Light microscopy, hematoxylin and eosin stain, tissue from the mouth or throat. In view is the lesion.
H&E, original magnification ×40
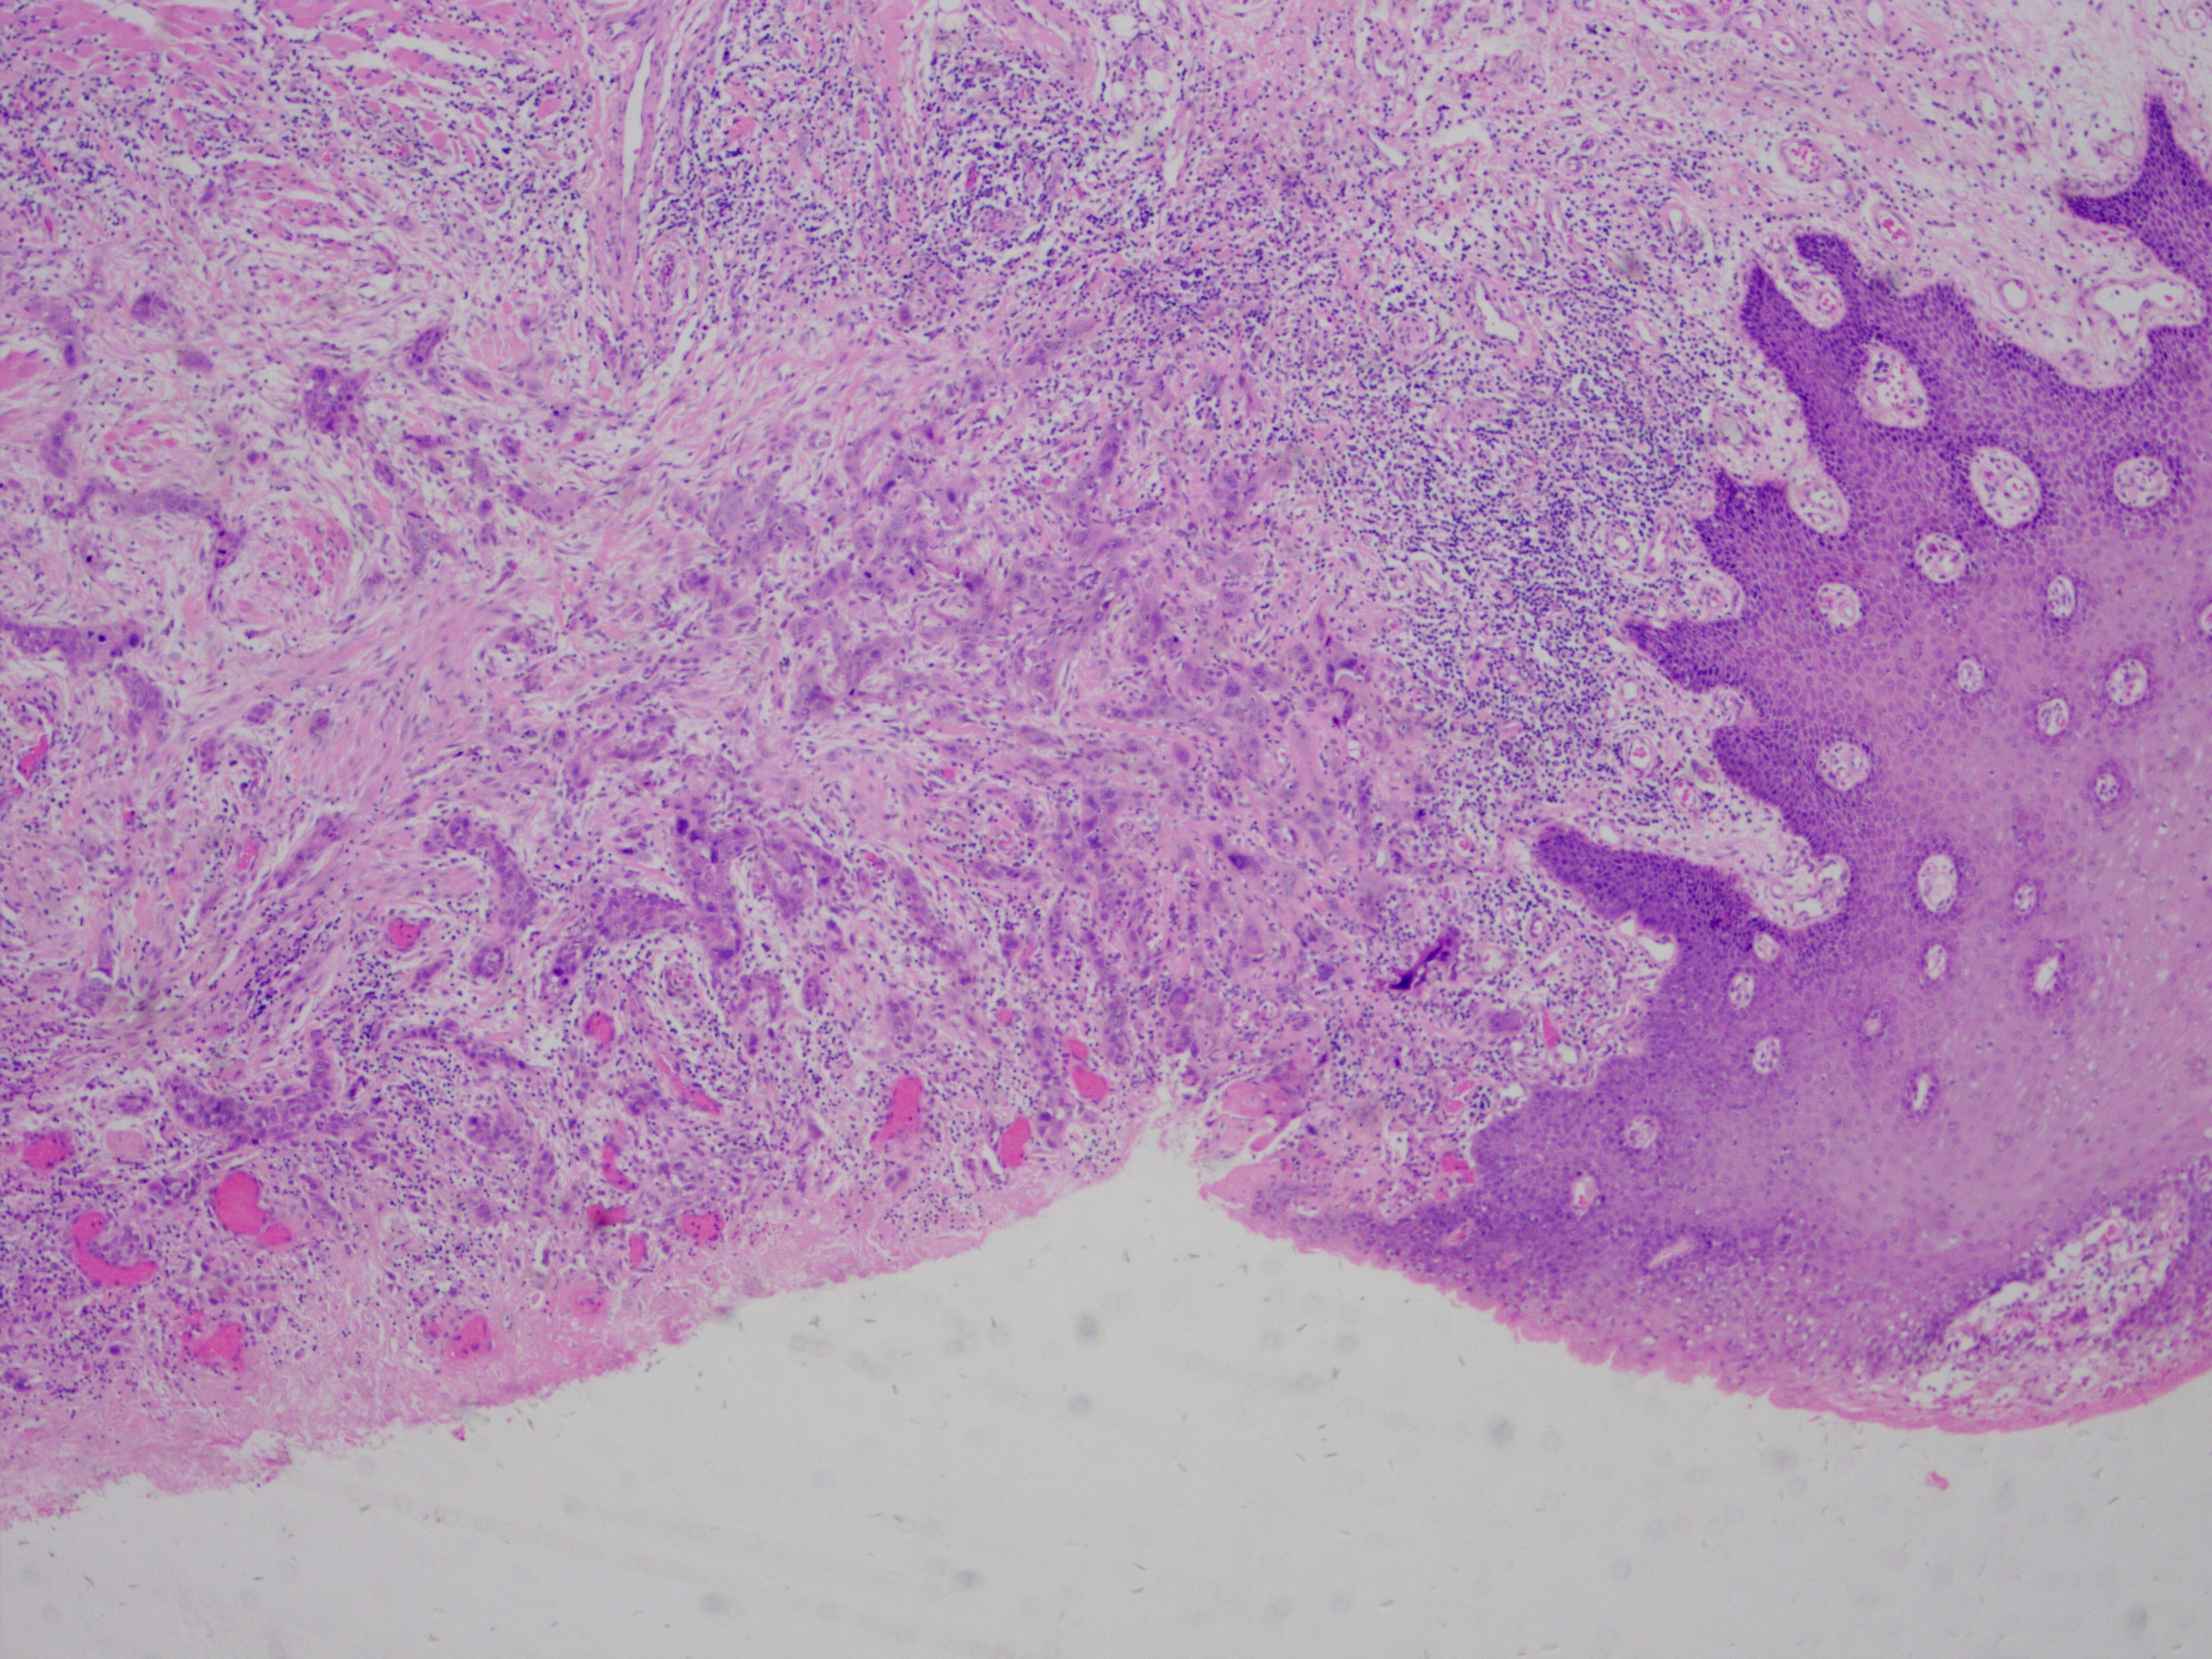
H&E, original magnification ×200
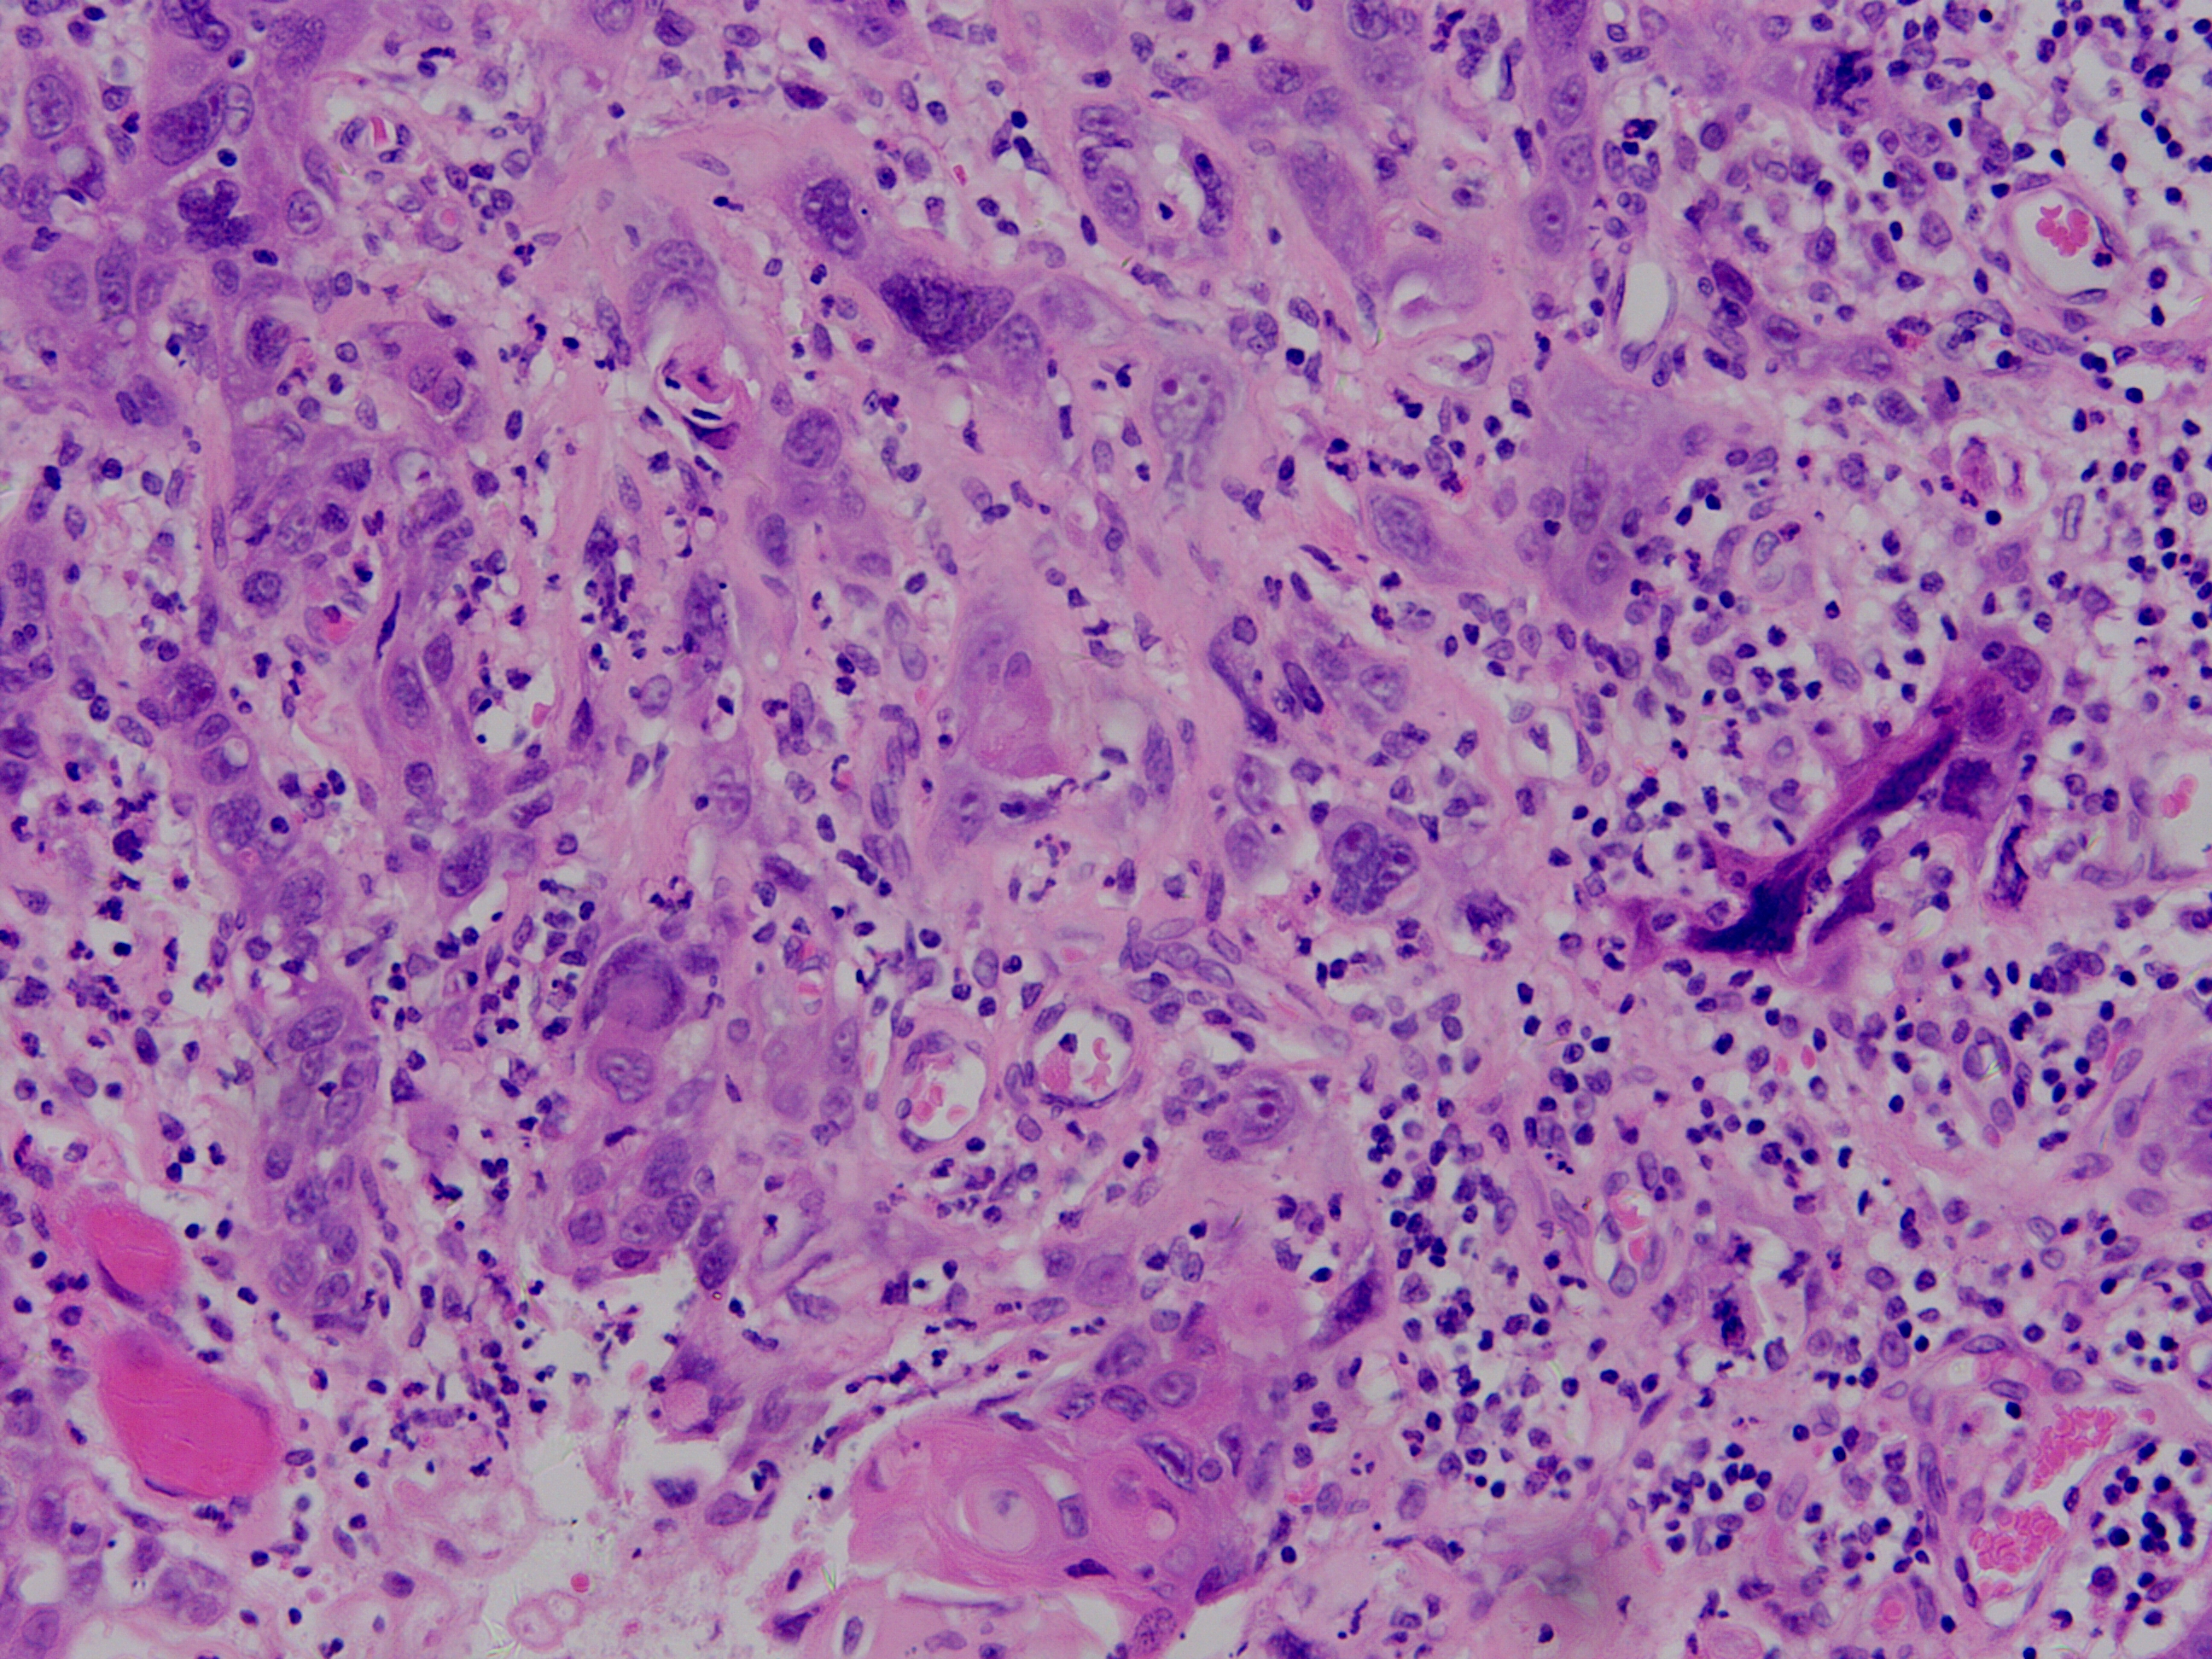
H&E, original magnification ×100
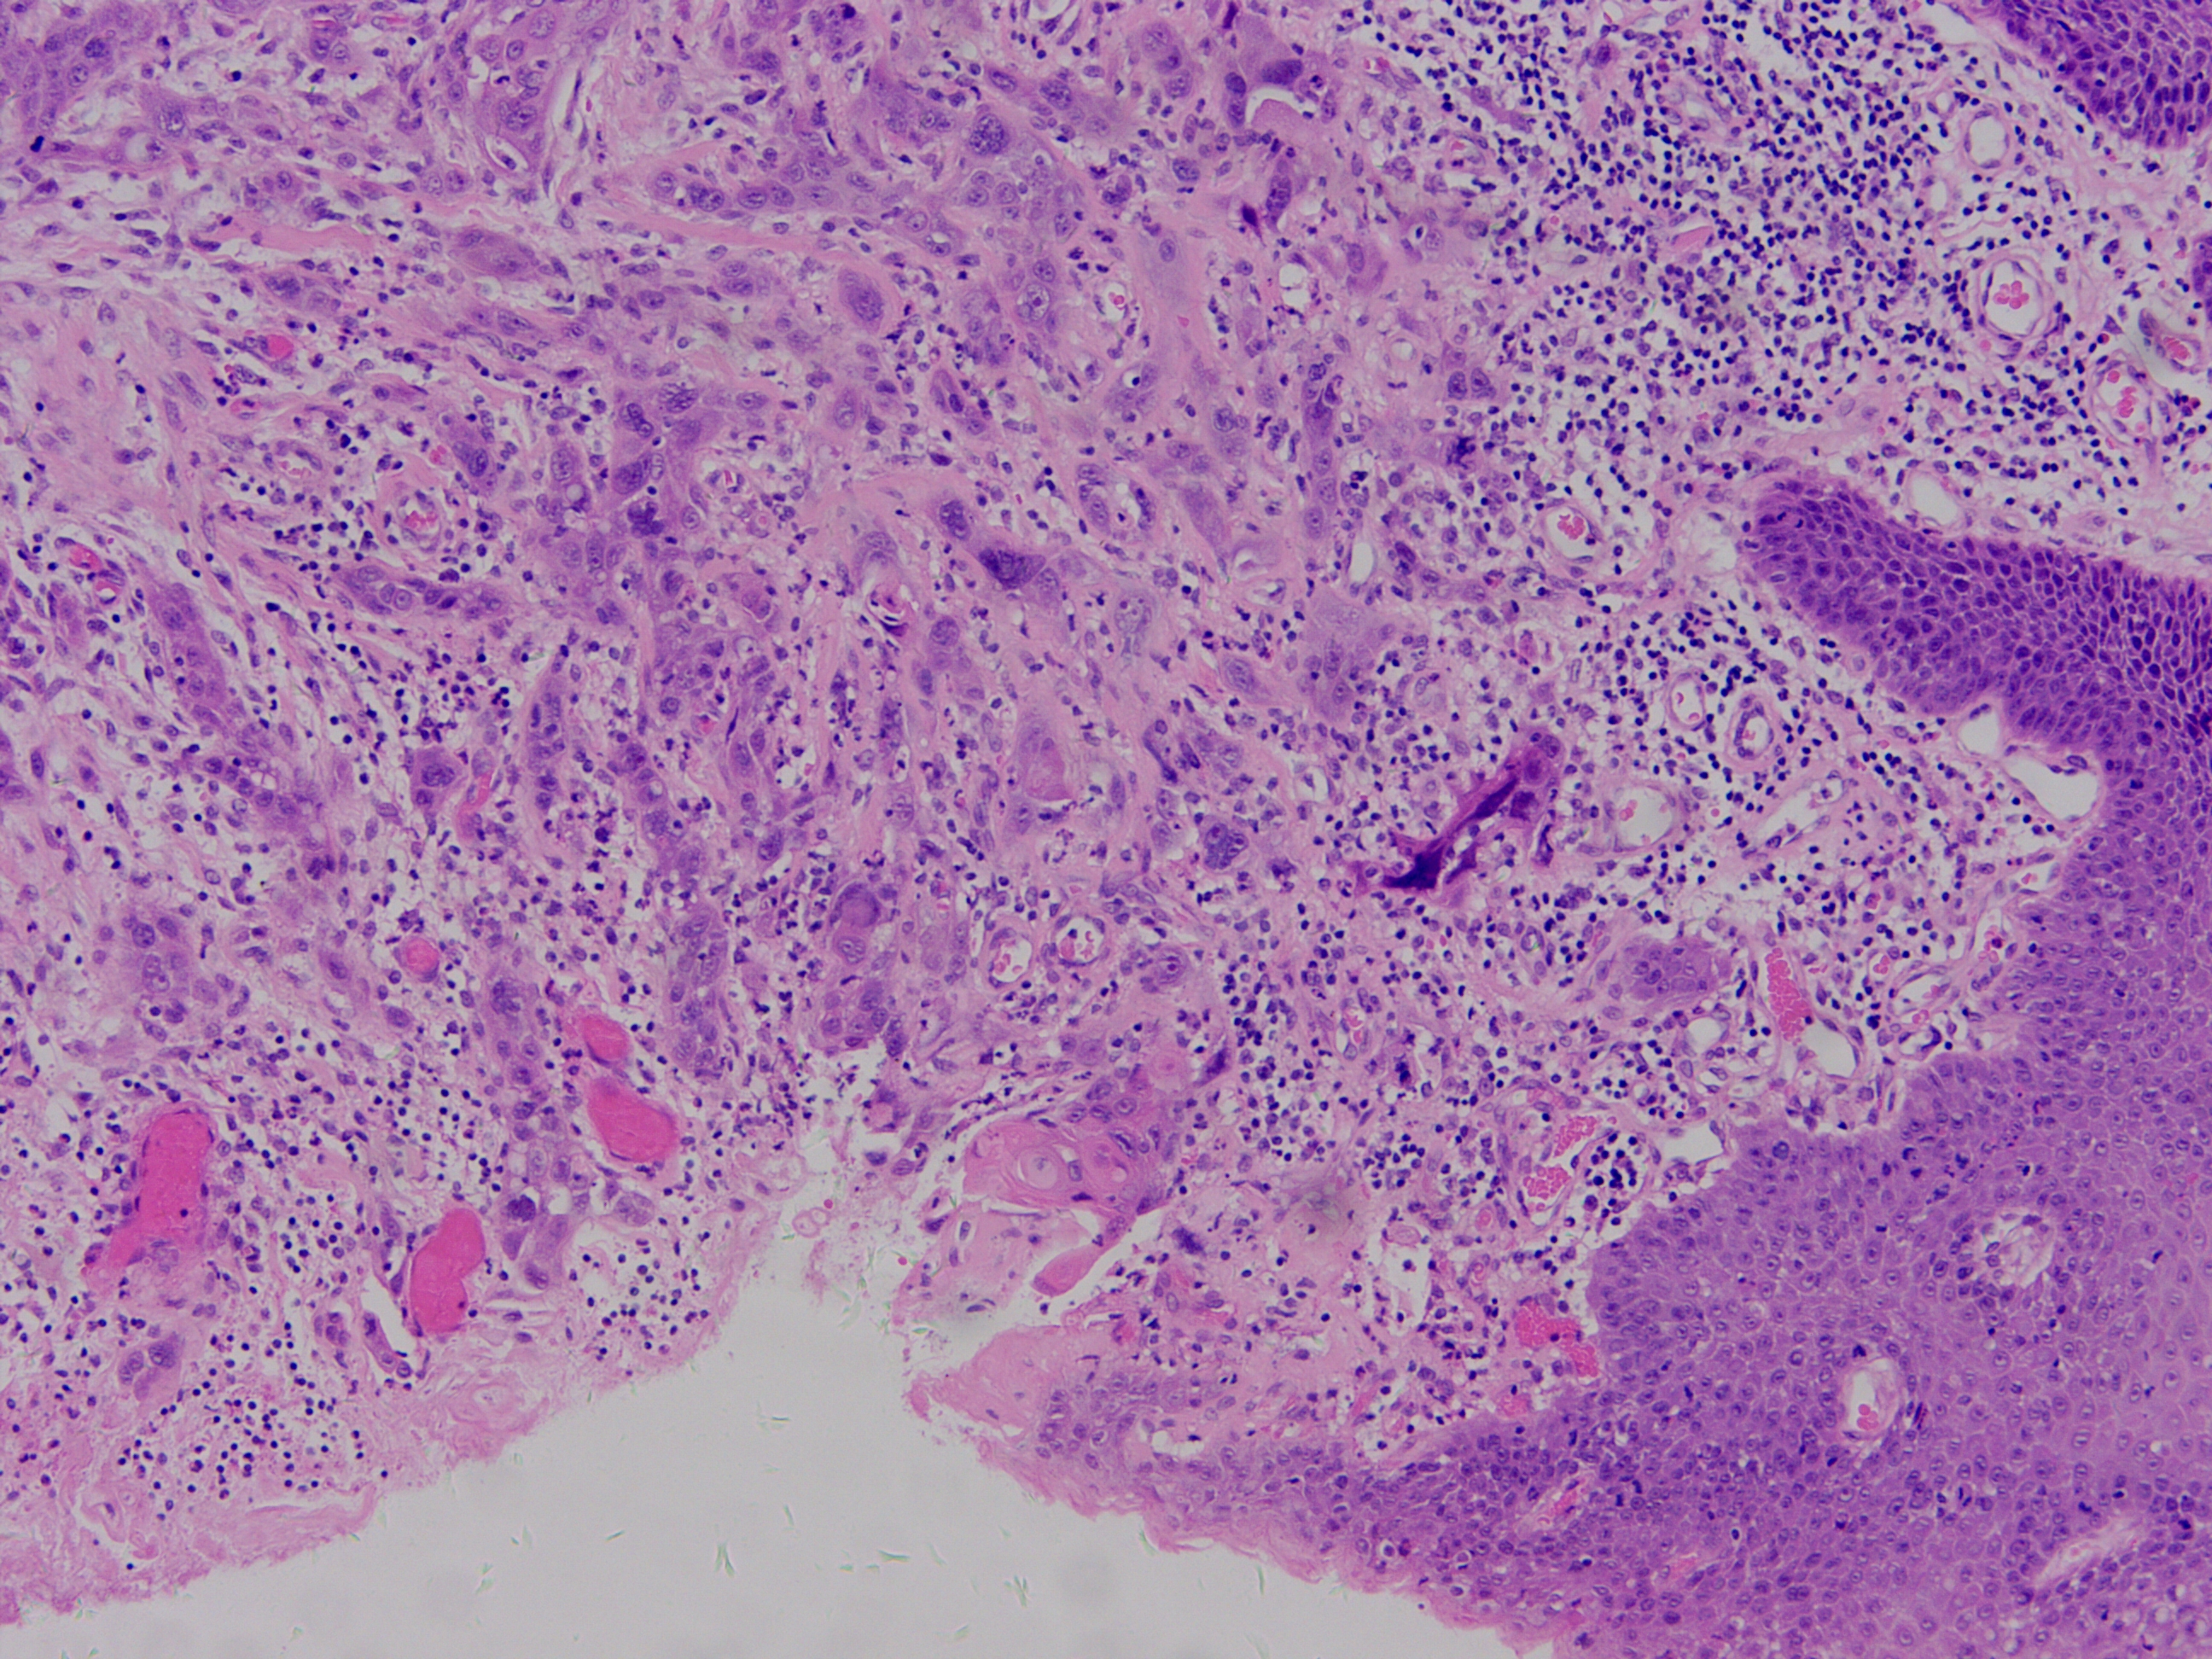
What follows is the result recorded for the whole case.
Diagnosis: squamous cell carcinoma
Differentiation: poorly differentiated